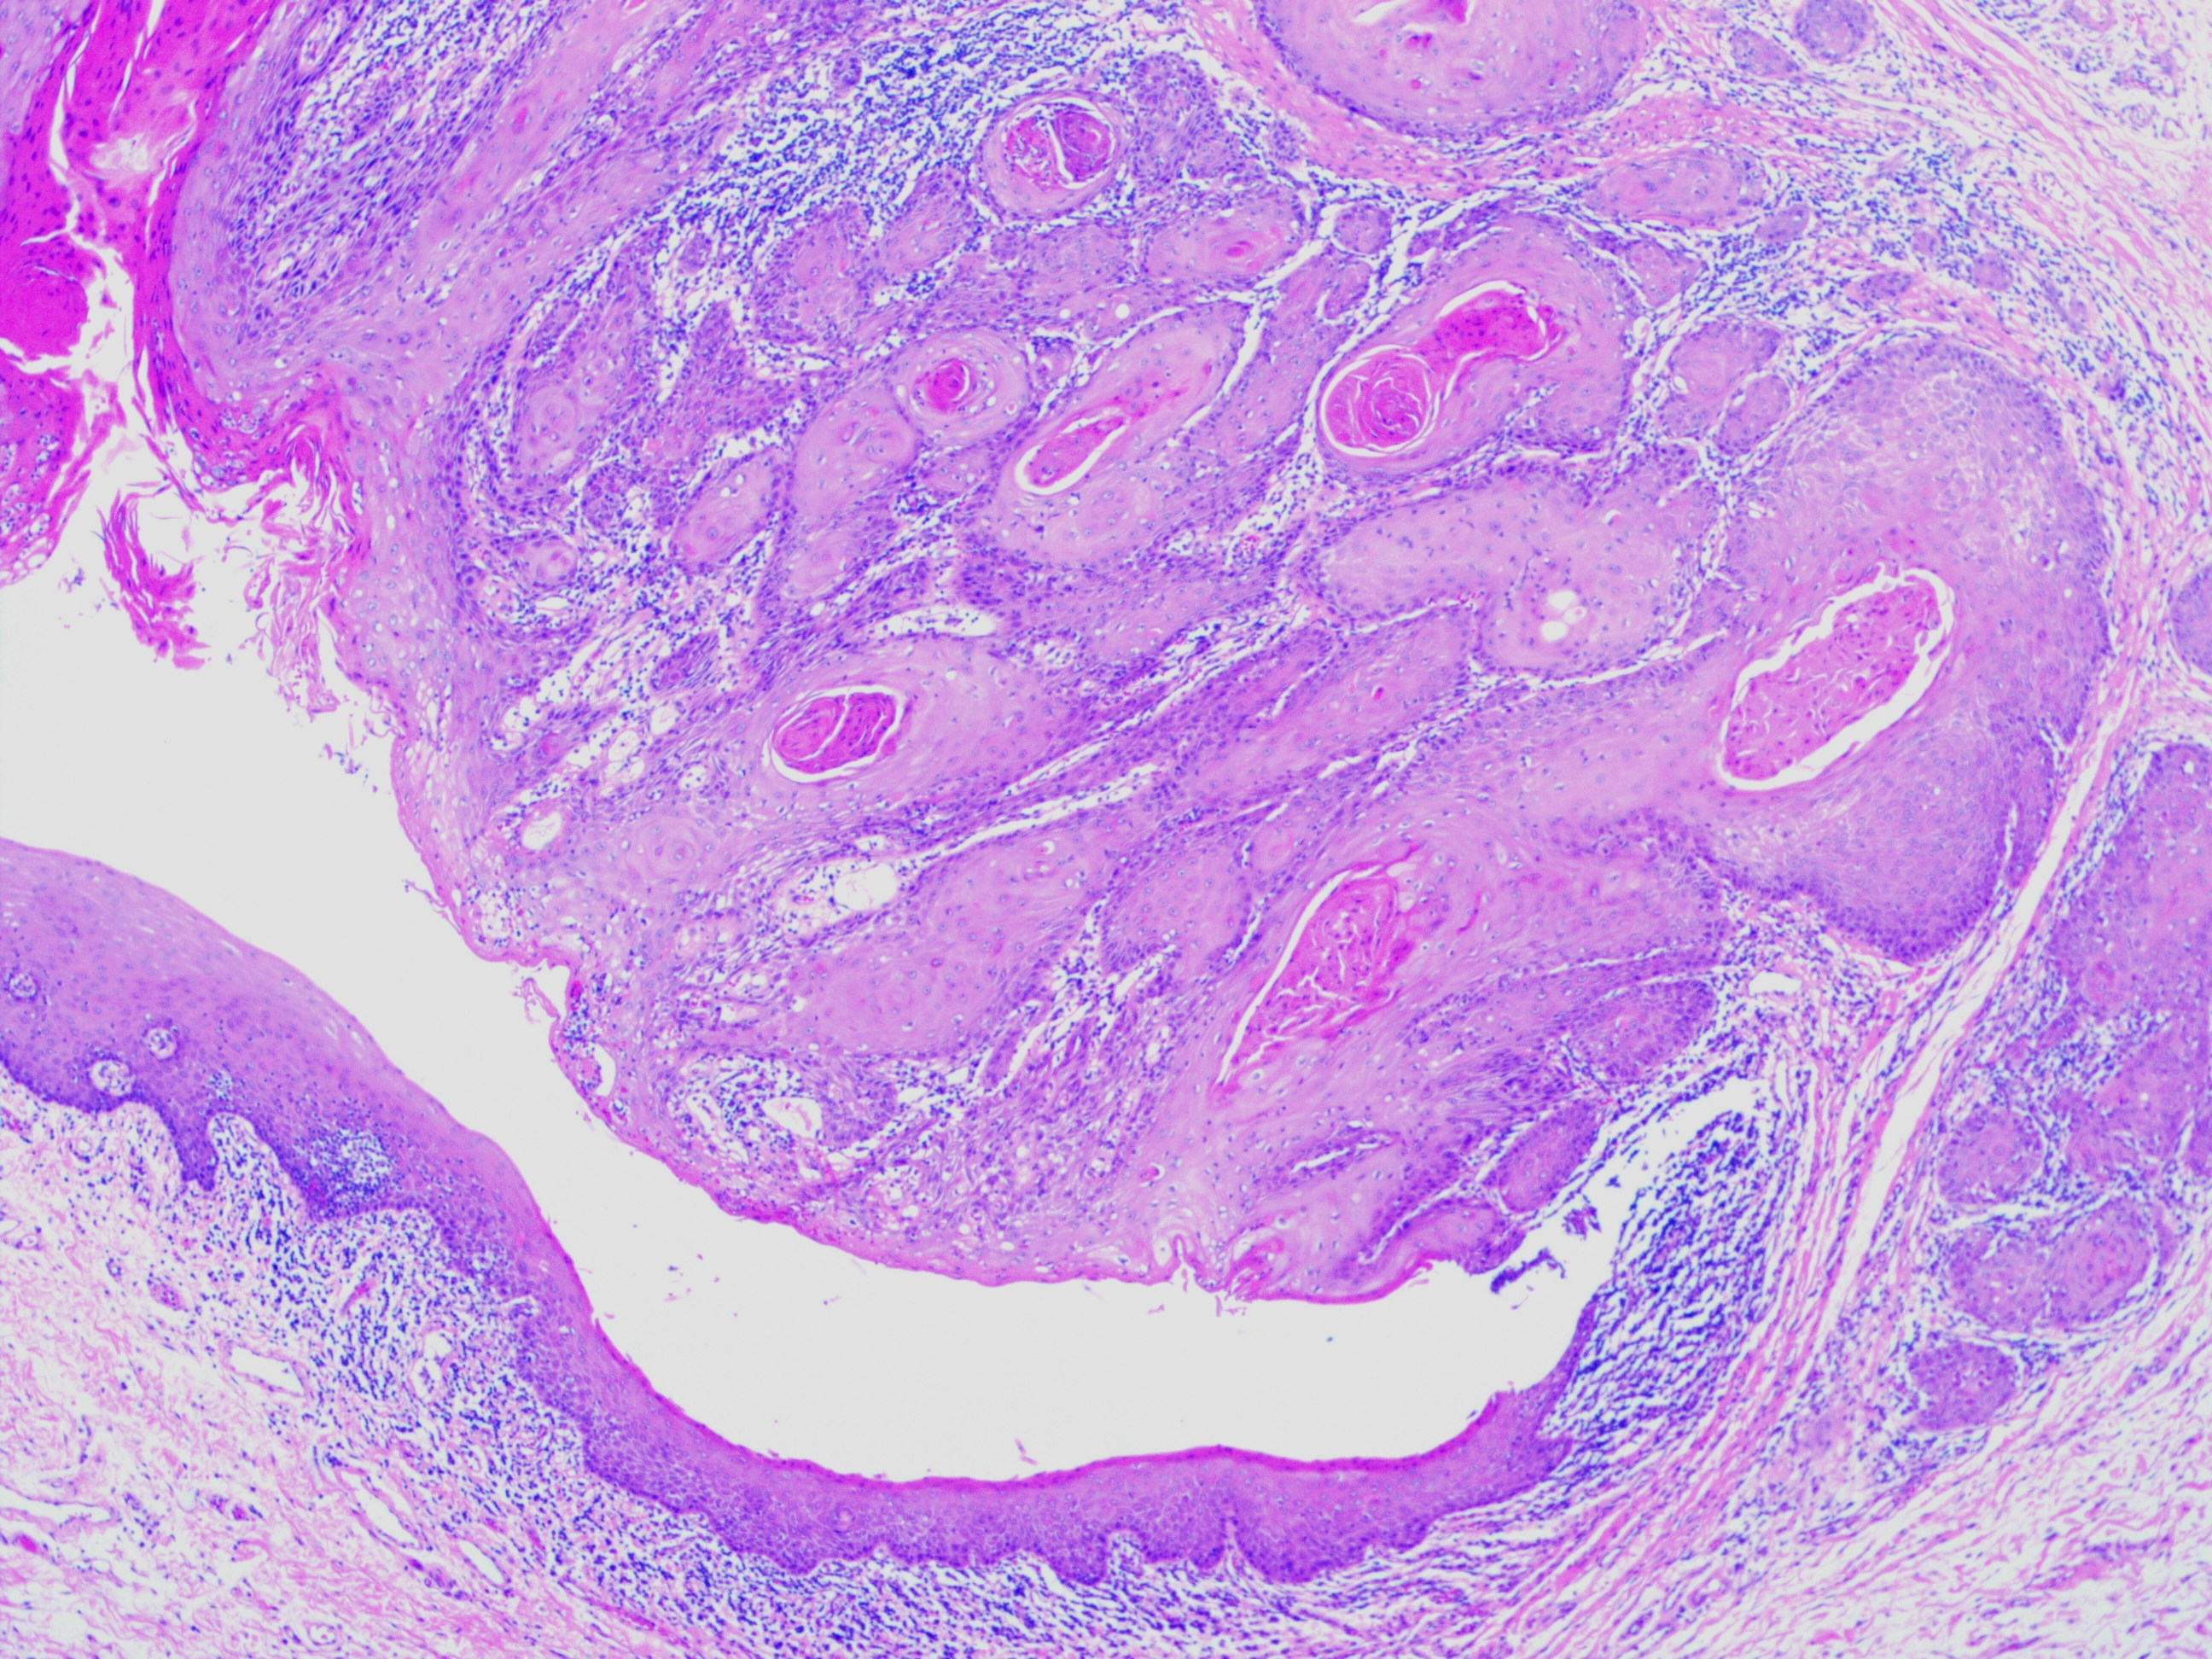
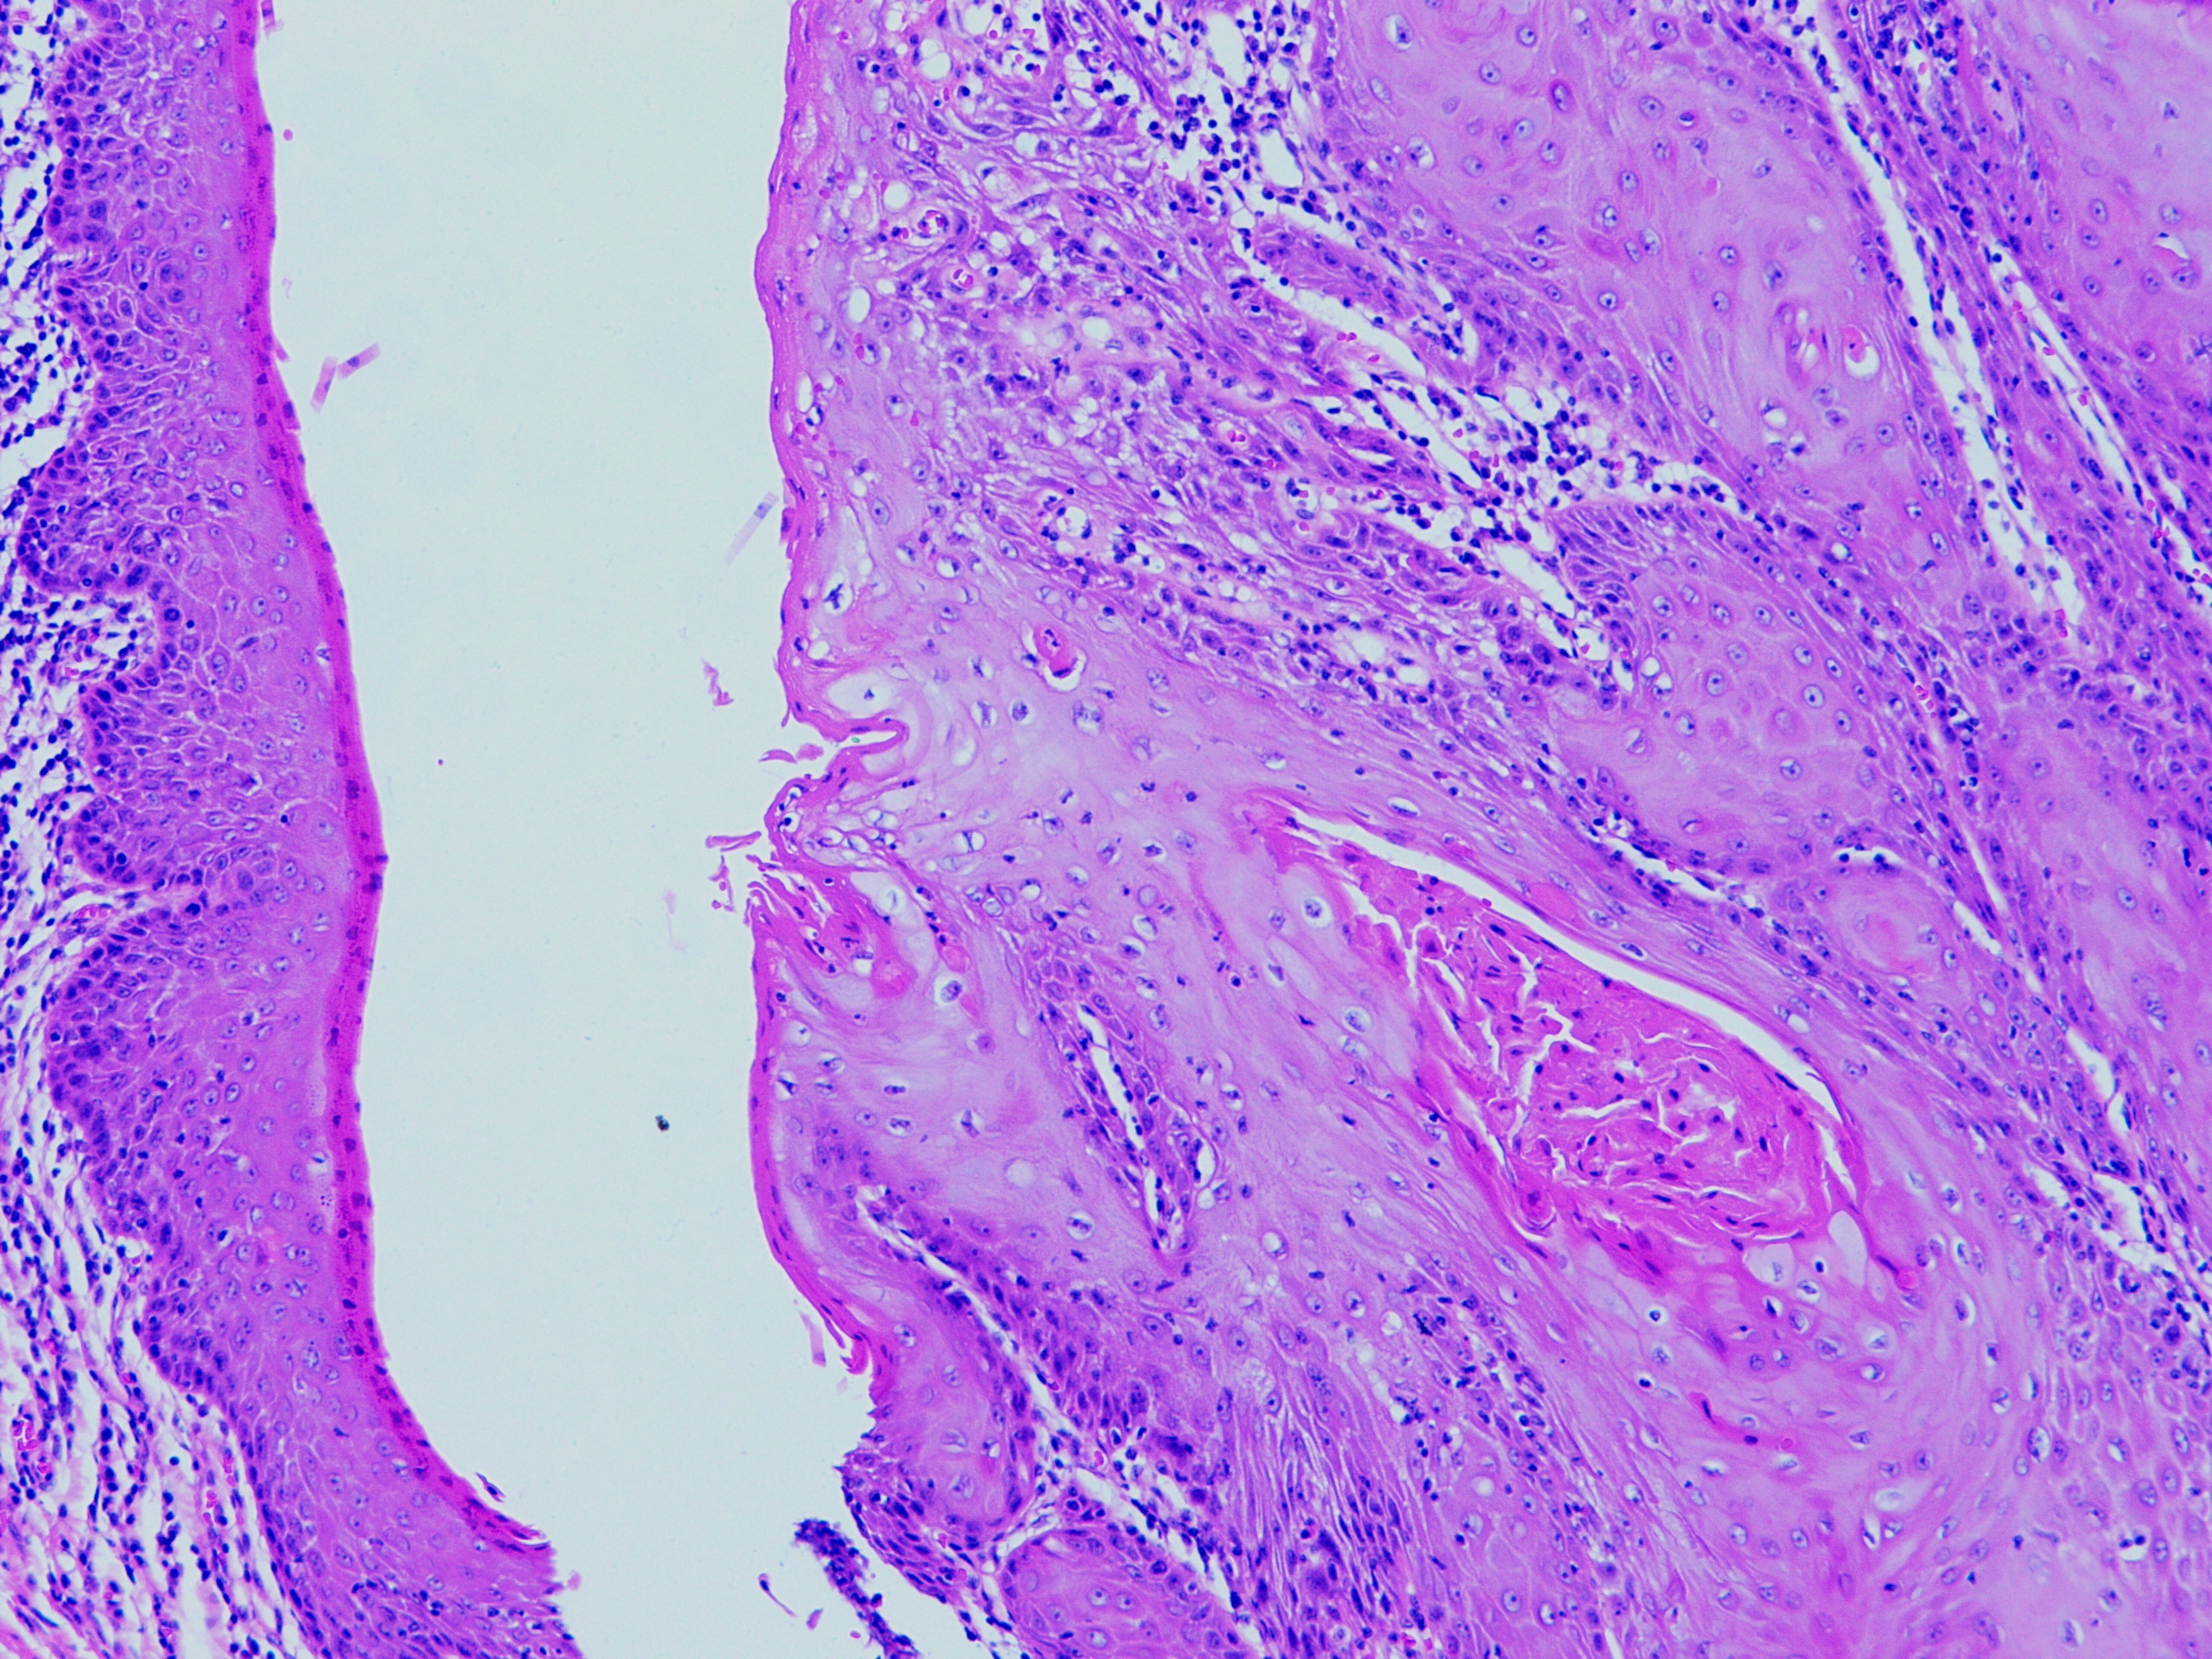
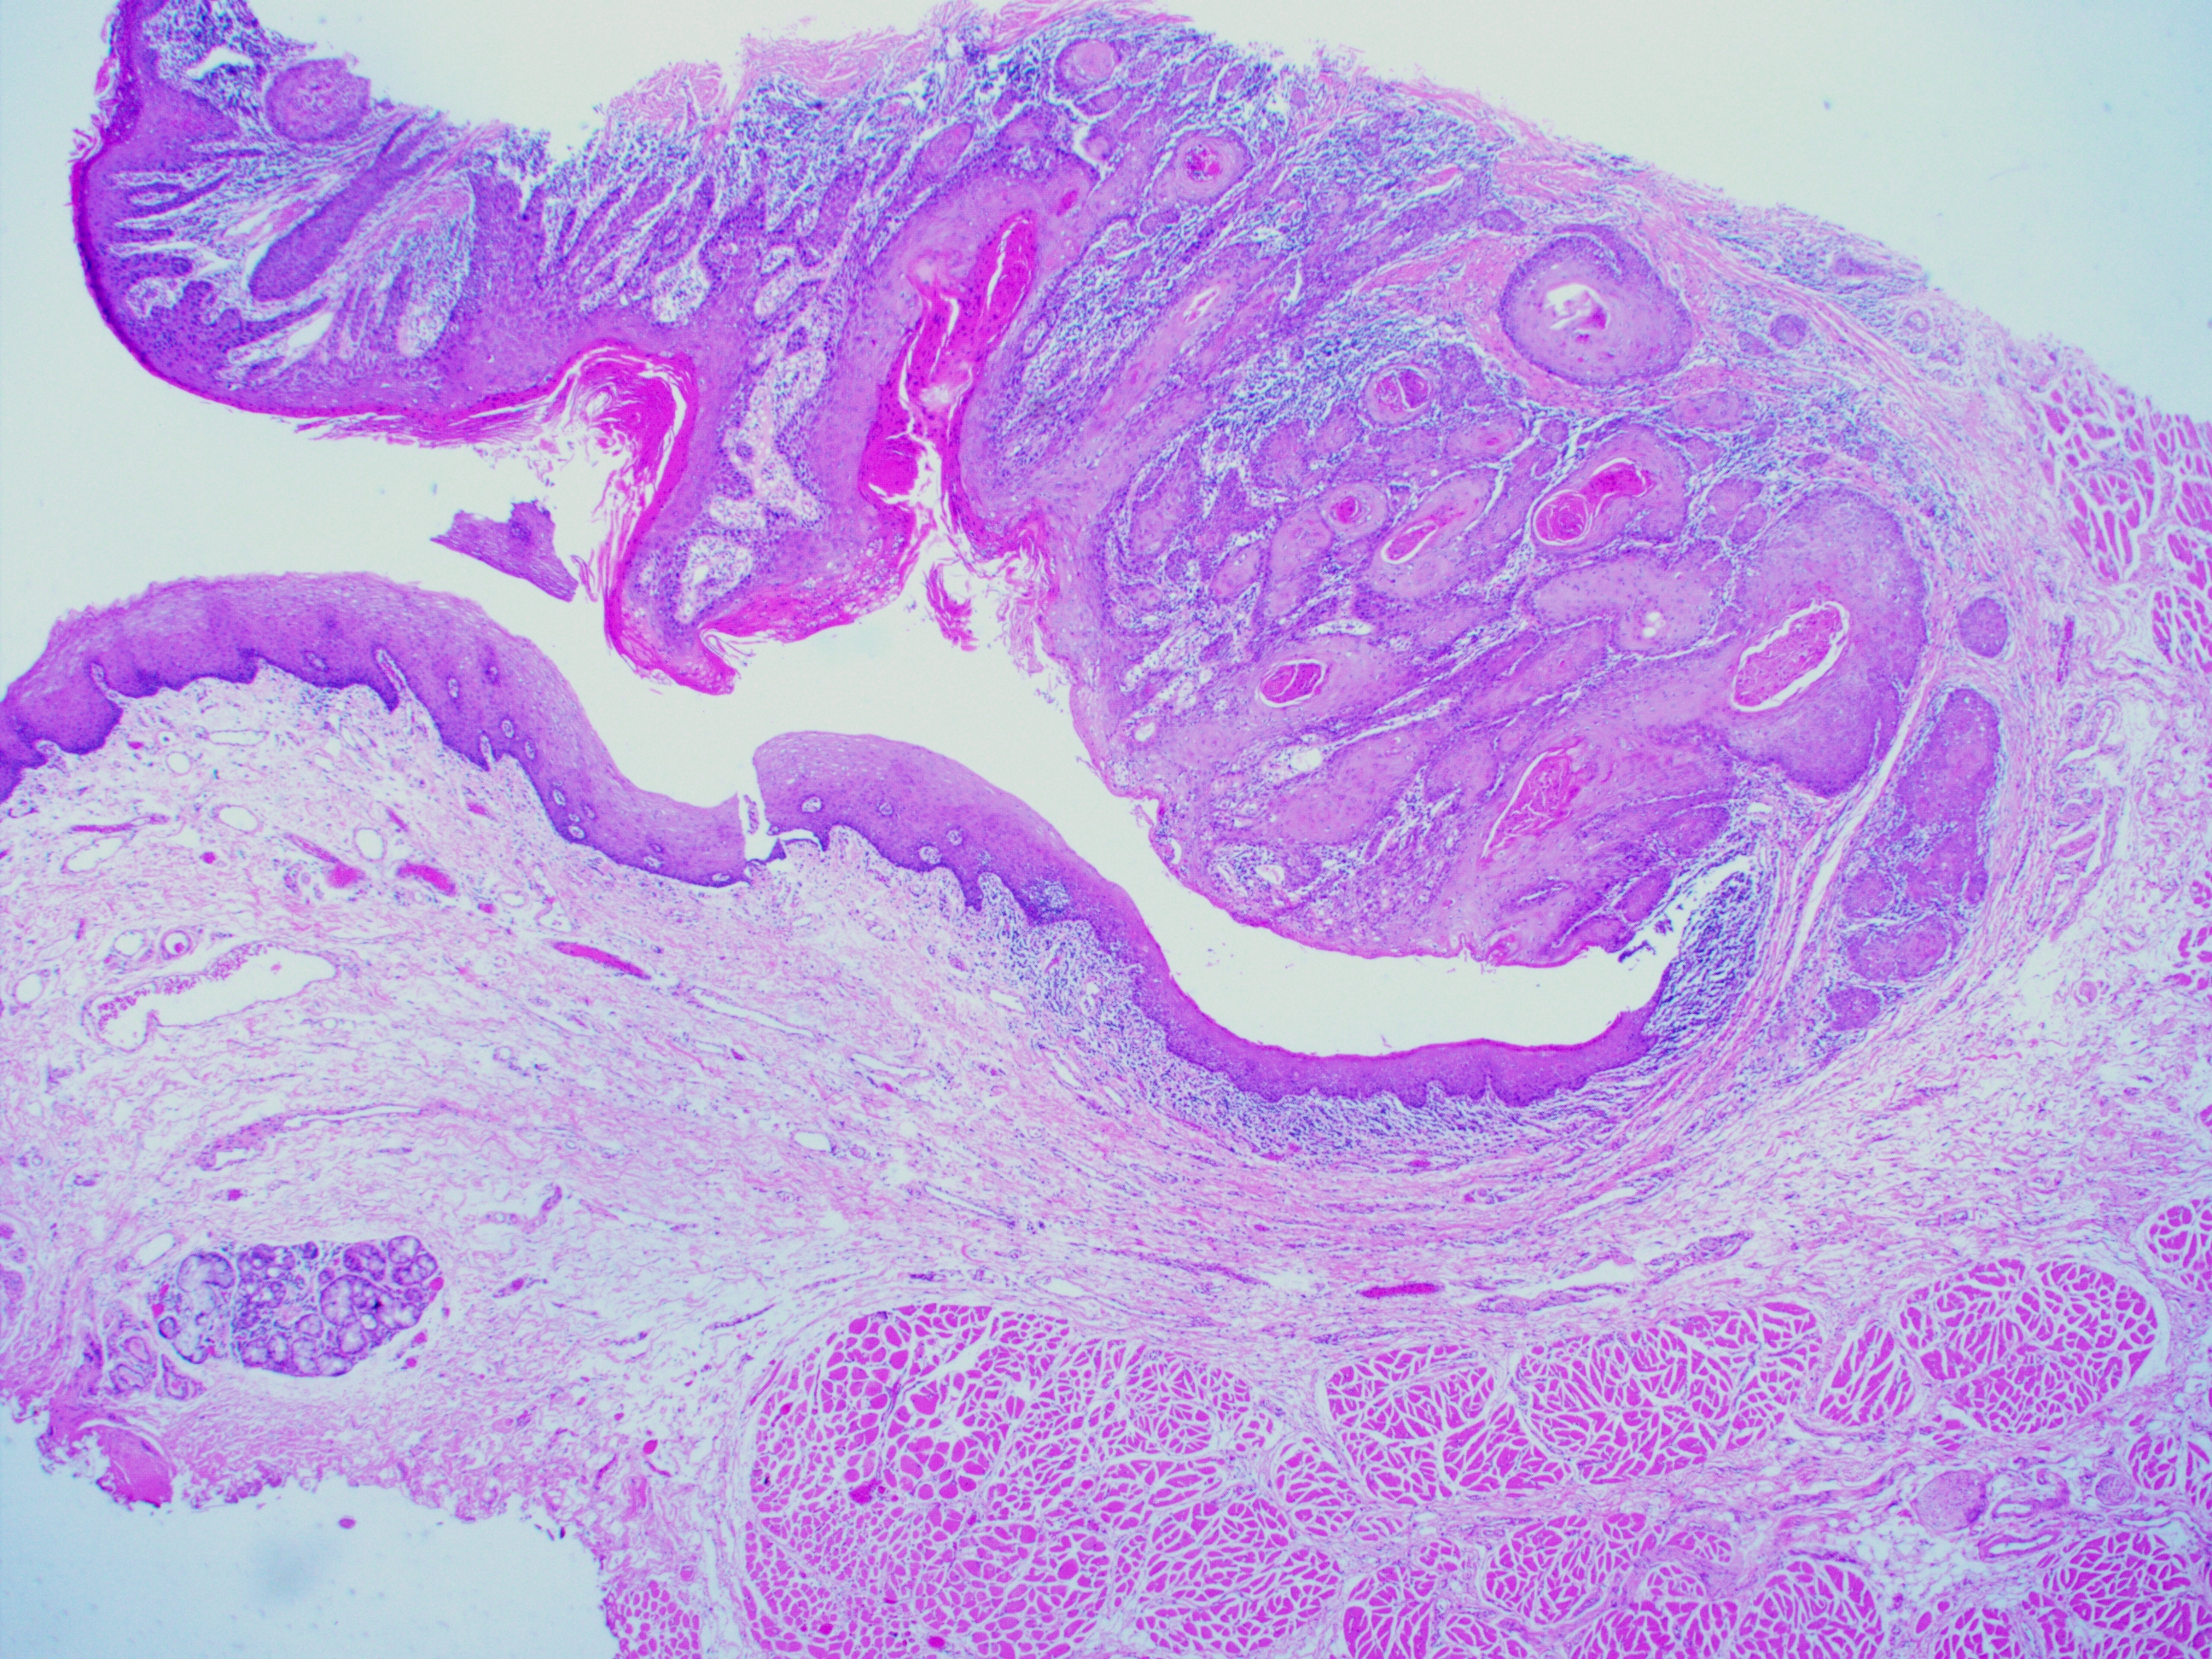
H&E-stained tissue from a patient who had surgery for a lesion of the gingiva or jaw. The photos show the lesion at original magnifications of x40, x100 and x20, in that order.
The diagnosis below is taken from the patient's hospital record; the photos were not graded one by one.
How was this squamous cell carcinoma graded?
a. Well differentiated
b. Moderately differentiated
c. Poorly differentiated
Answer: a. Well differentiated.